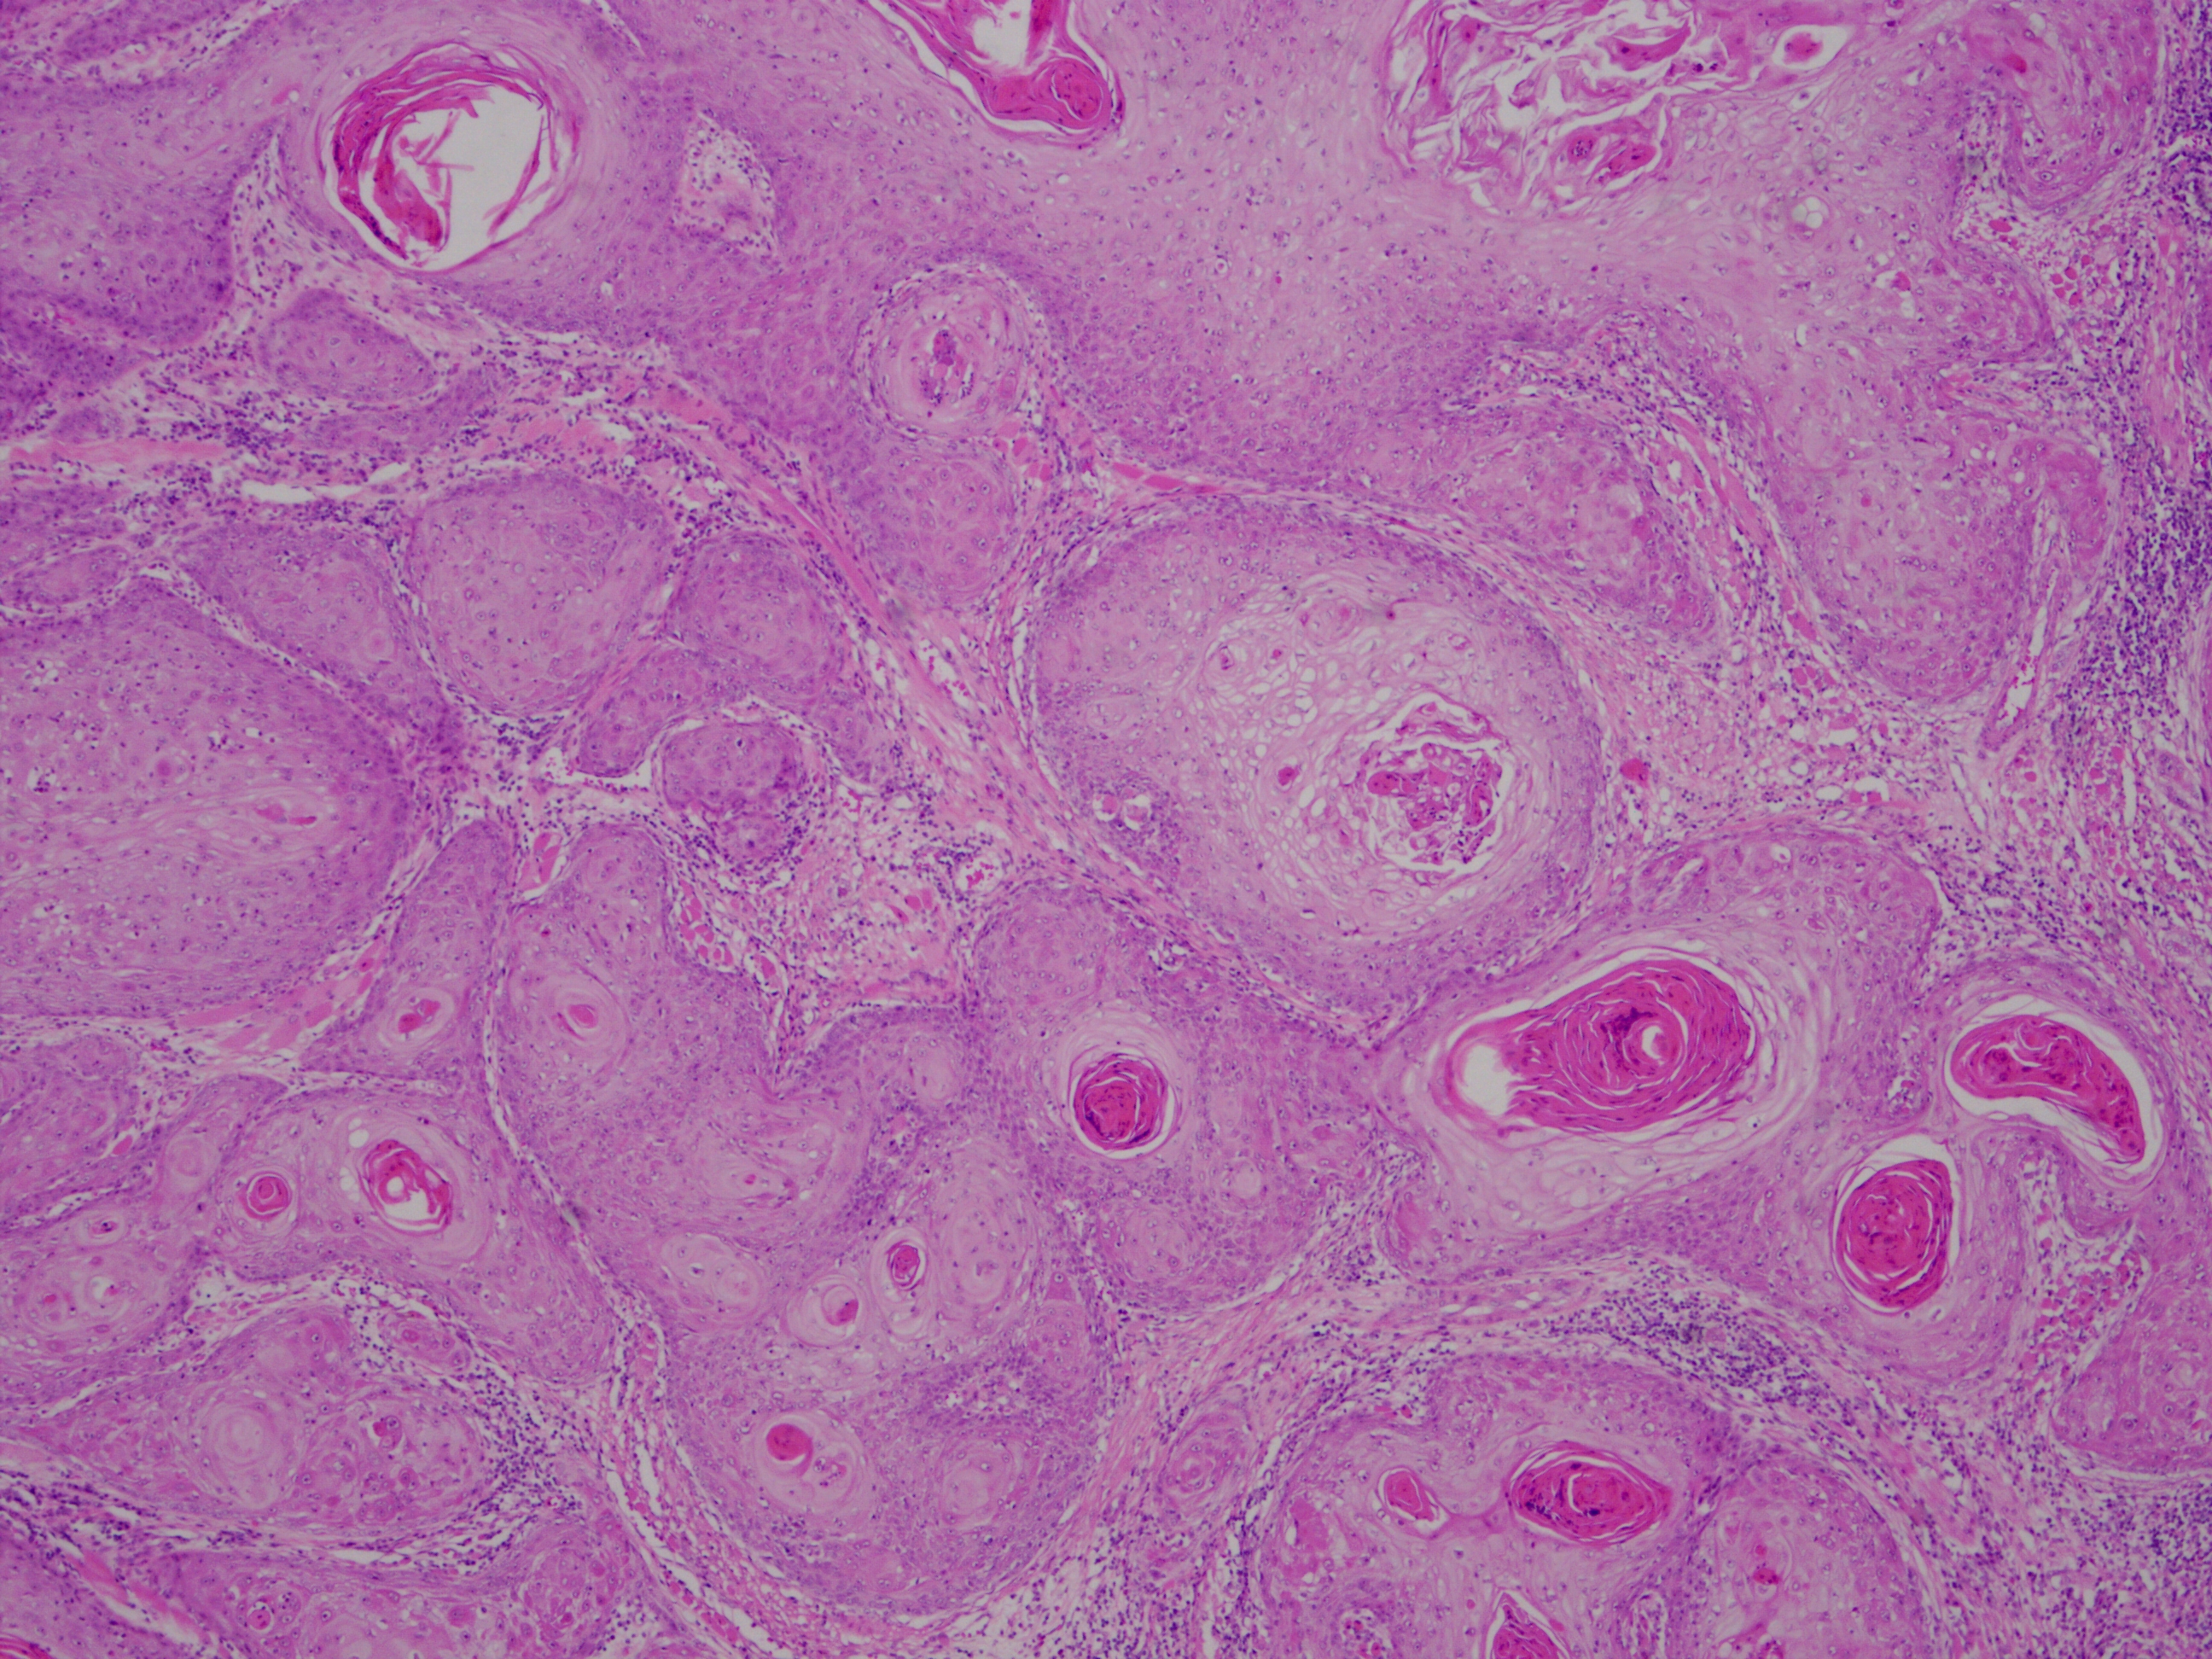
Above: original magnification ×40.
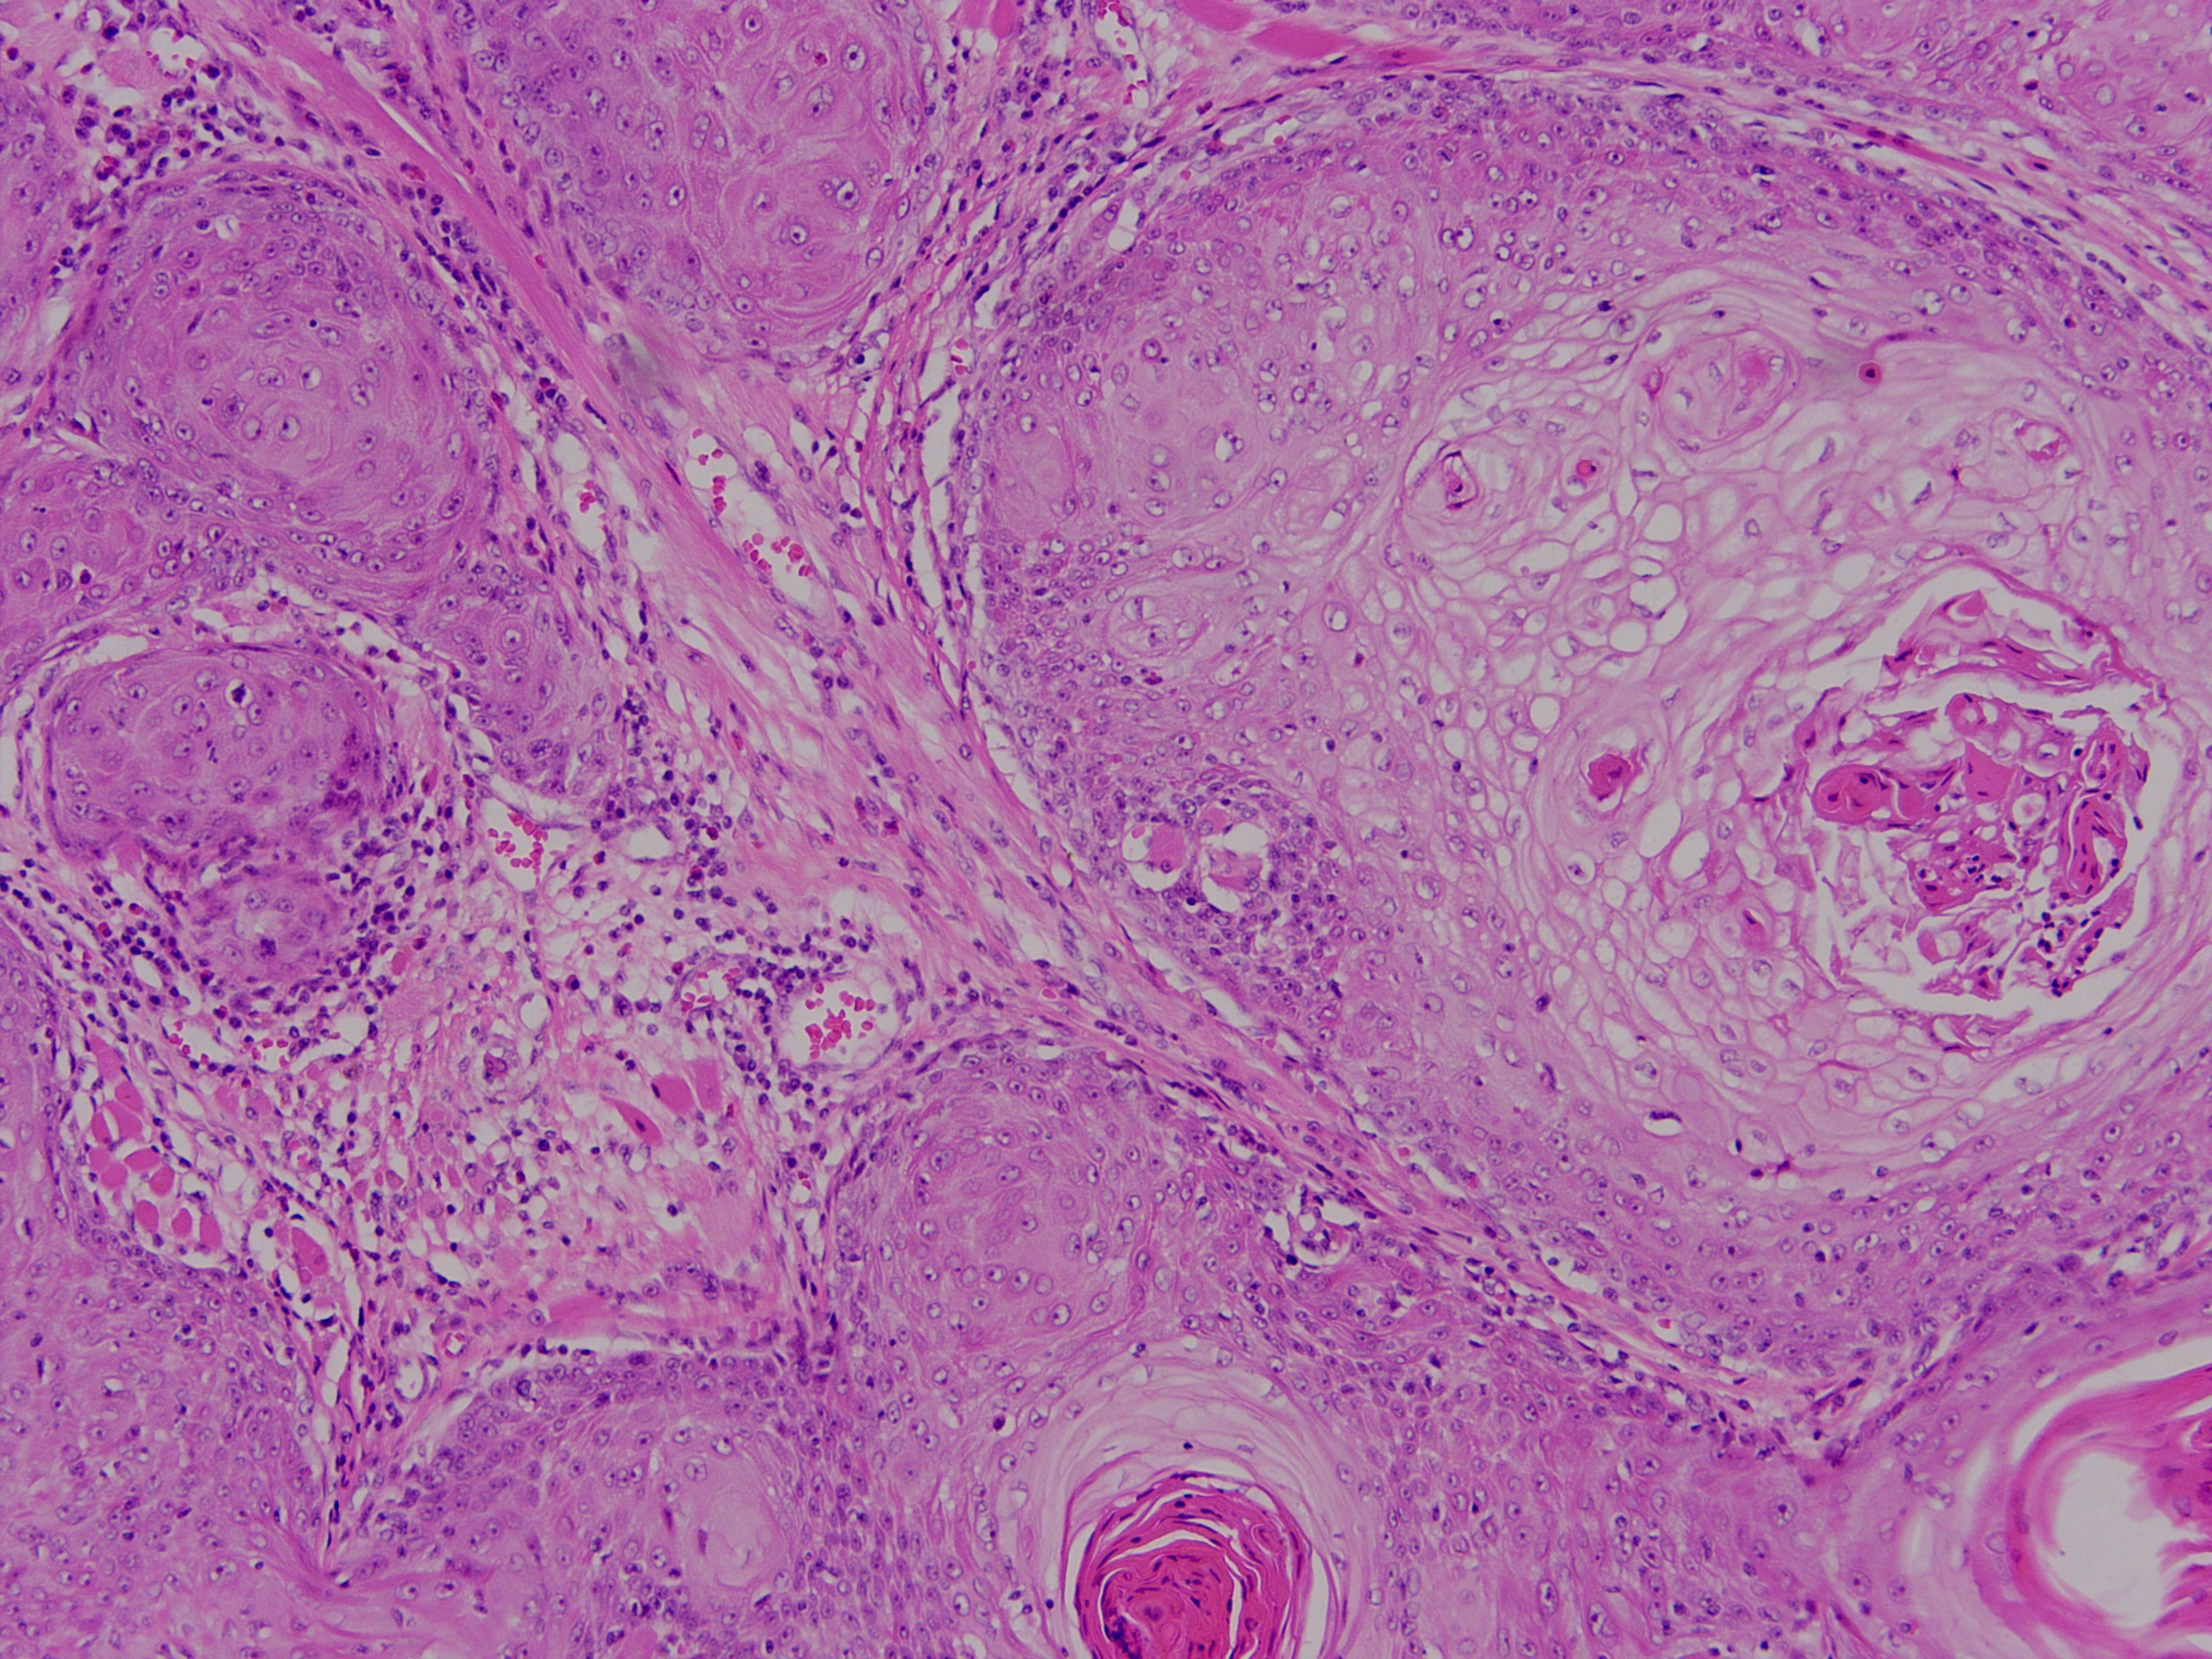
Above: original magnification ×100.
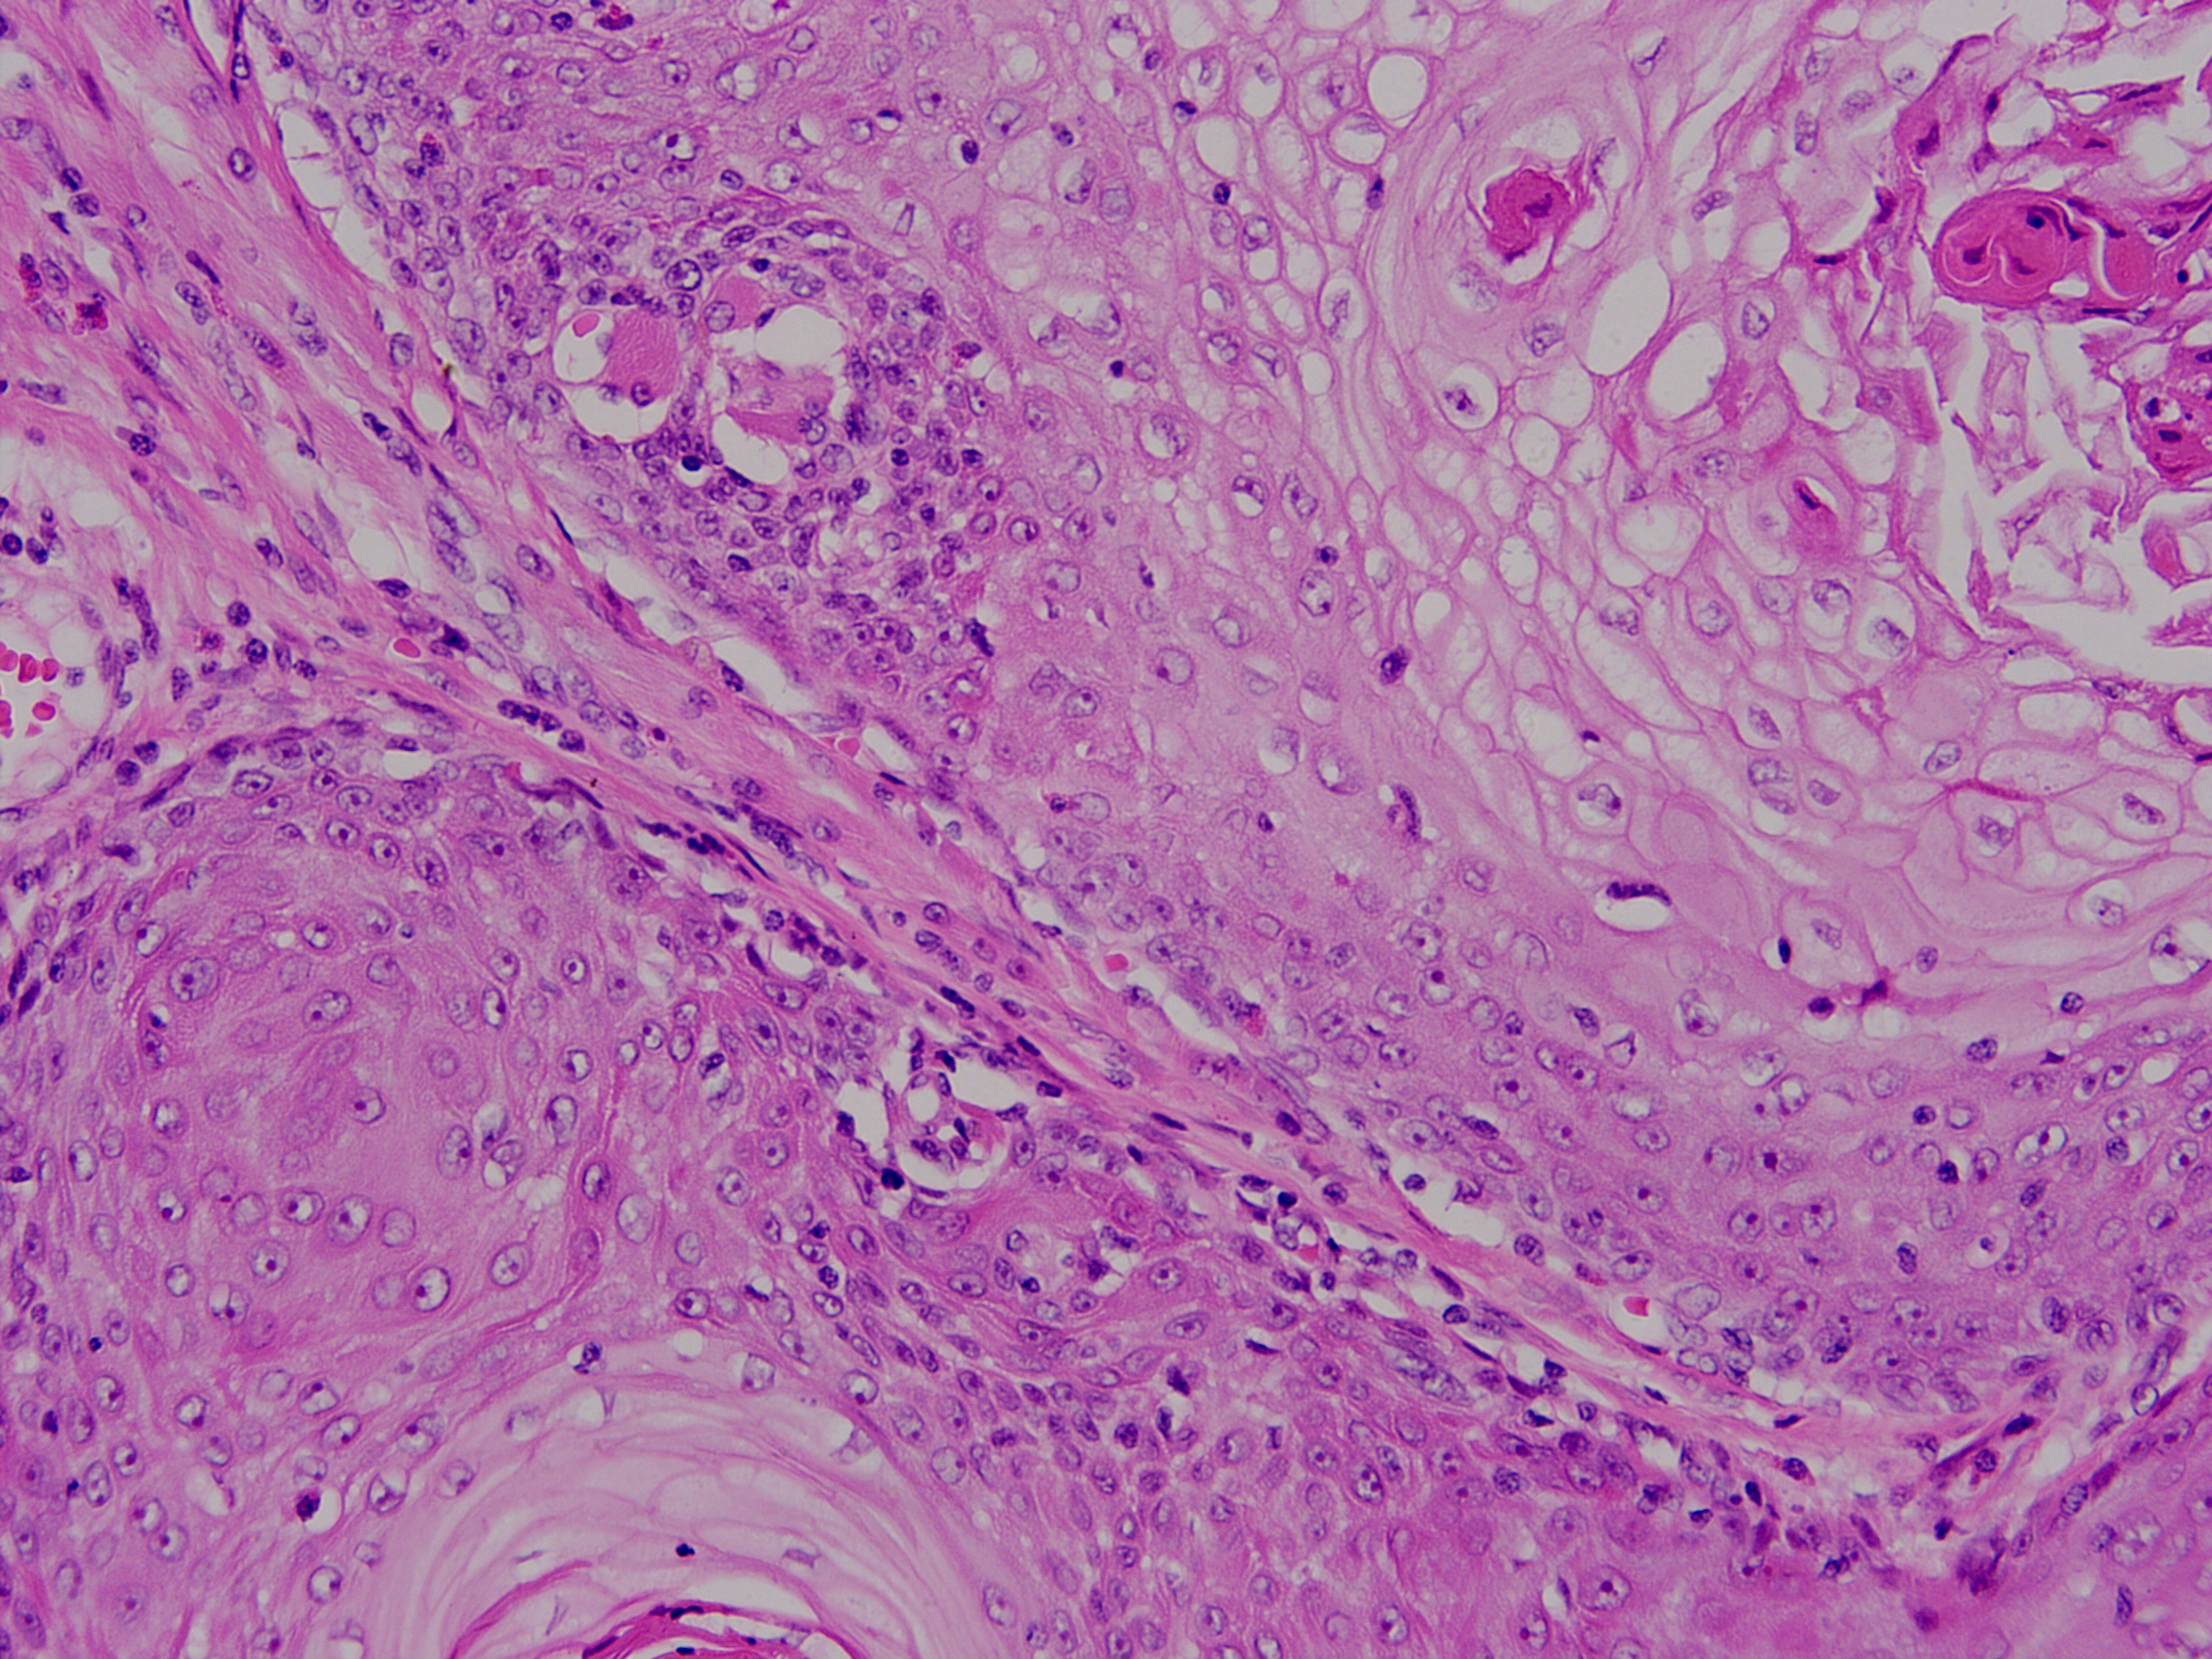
Above: original magnification ×200.
Formalin-fixed, paraffin-embedded tissue from the tongue, stained with H&E; three microscope photos from the center of the lesion.
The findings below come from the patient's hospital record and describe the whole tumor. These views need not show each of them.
Diagnosis: squamous cell carcinoma
Histologic grade: moderately differentiated
Vascular invasion: not recorded
Perineural invasion (PNI): present
Regional lymph node metastasis: present
Surgical margin: clear of tumor